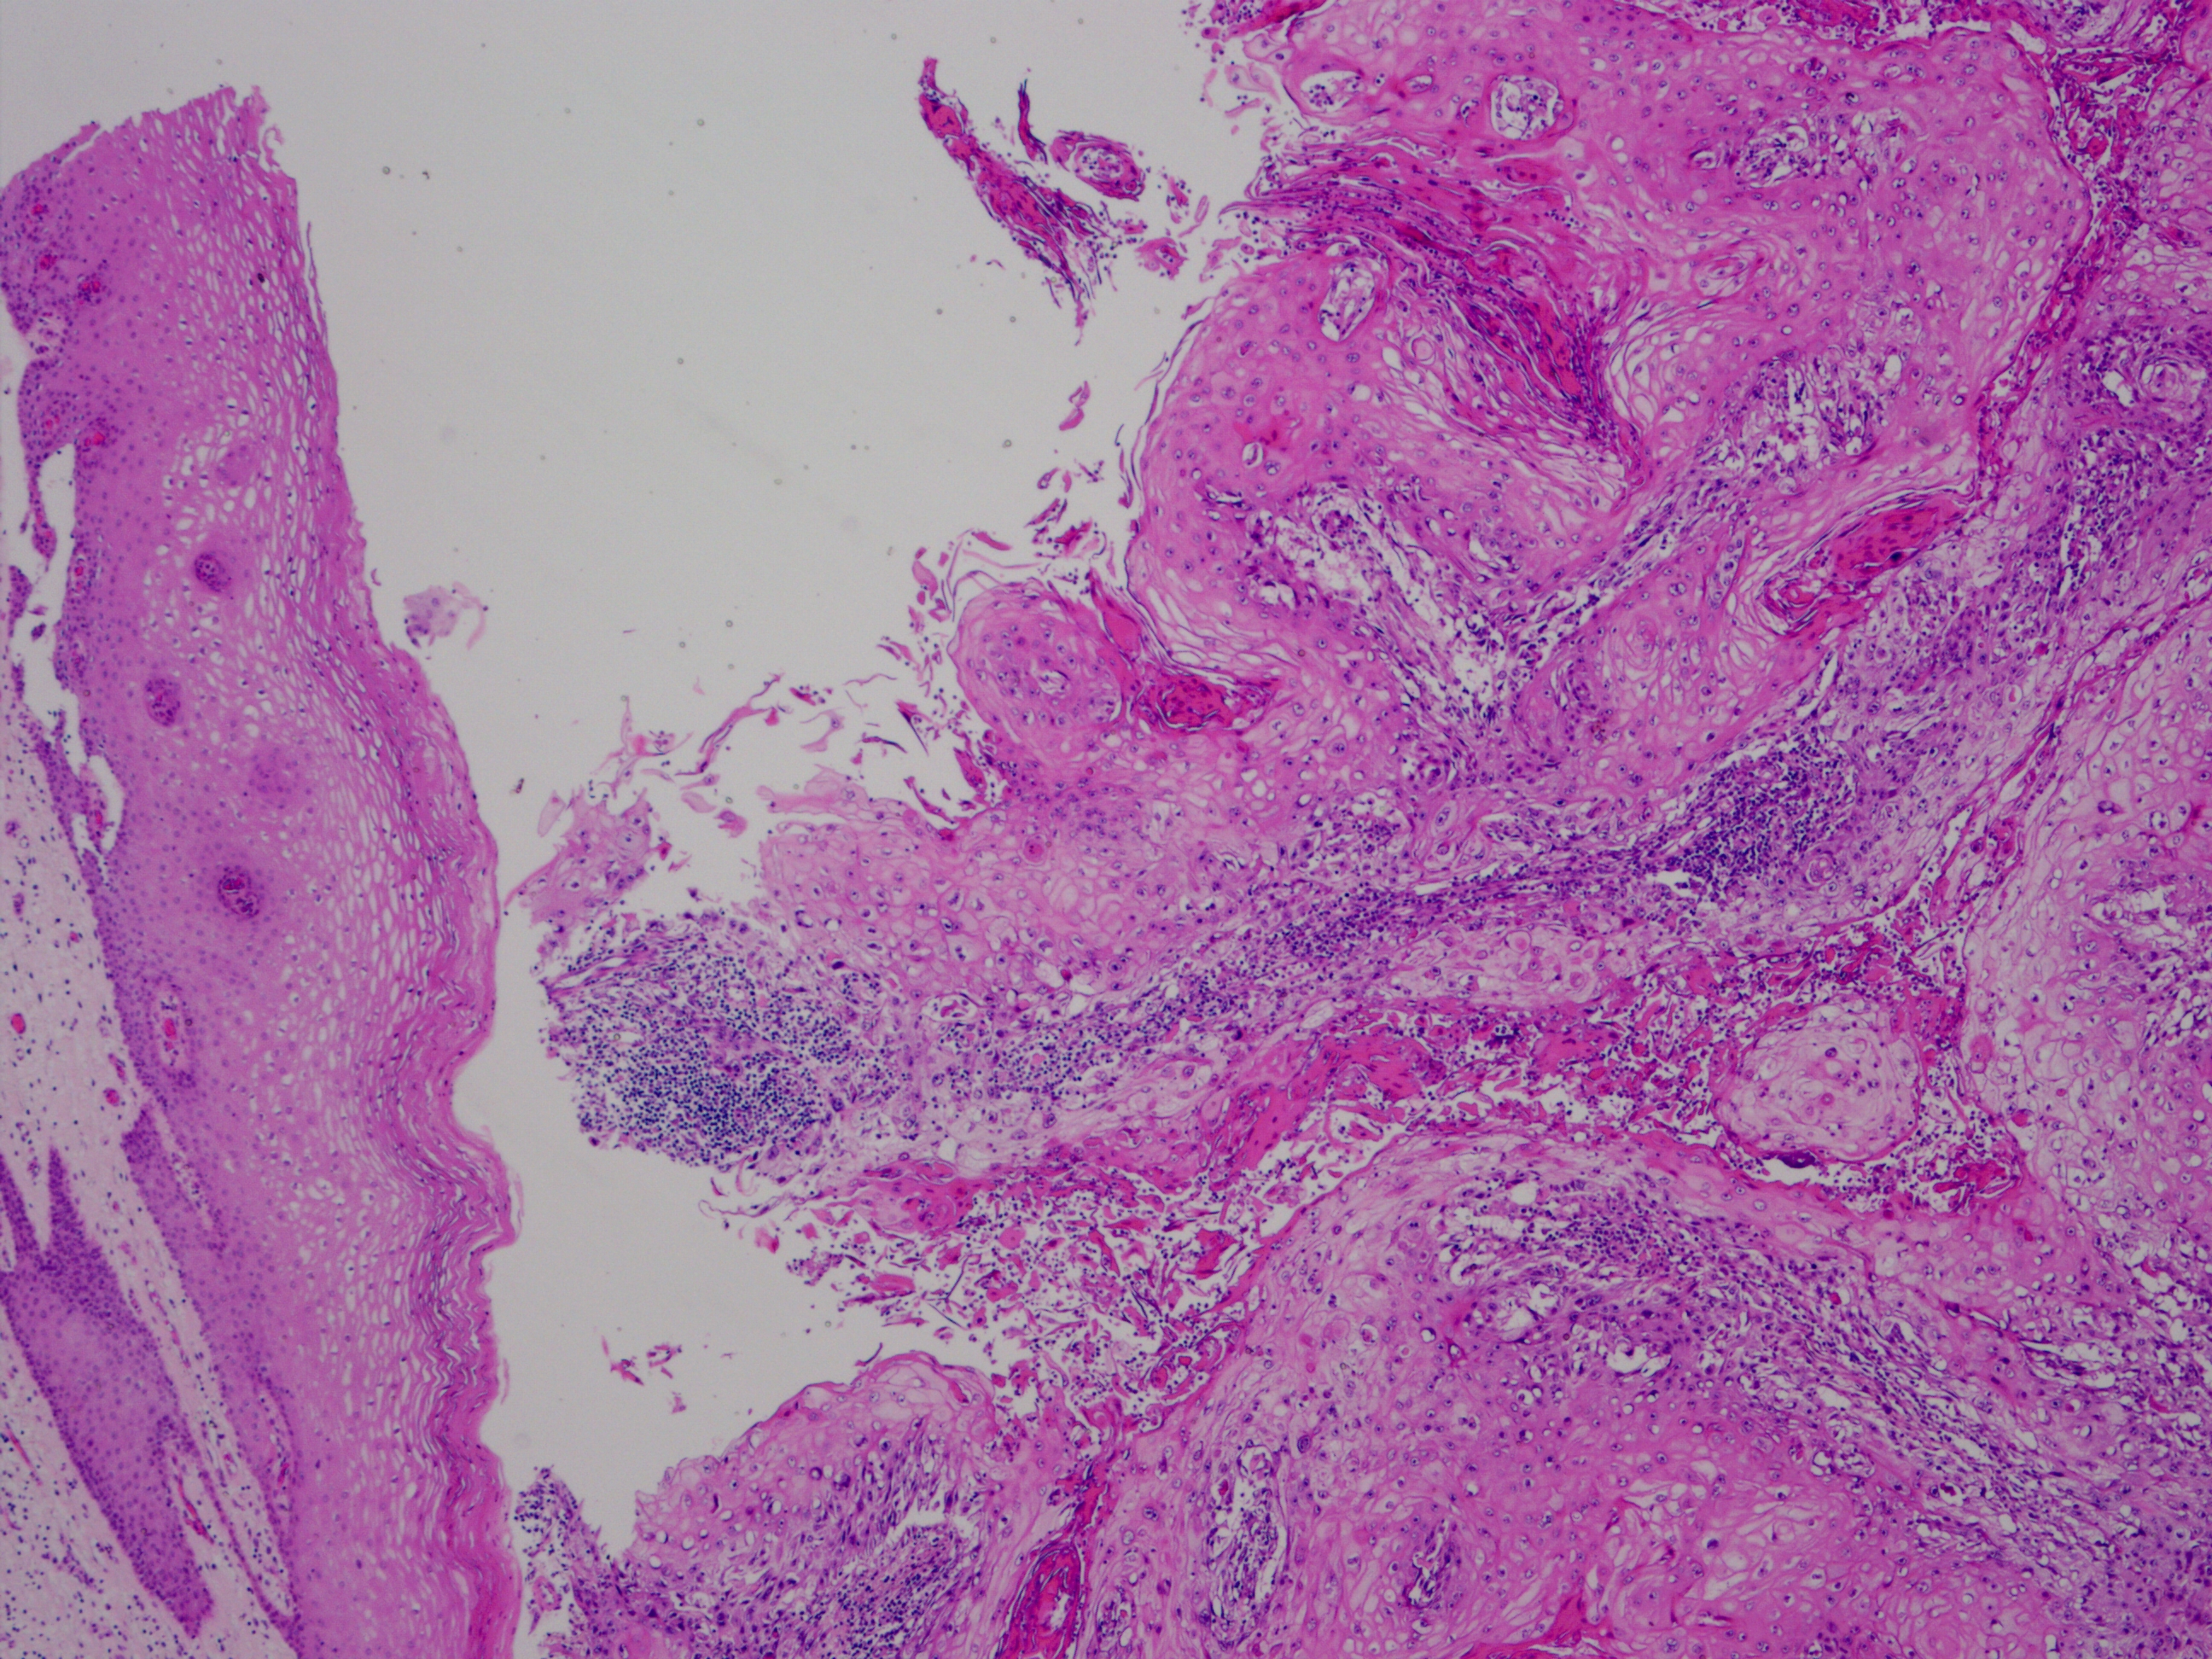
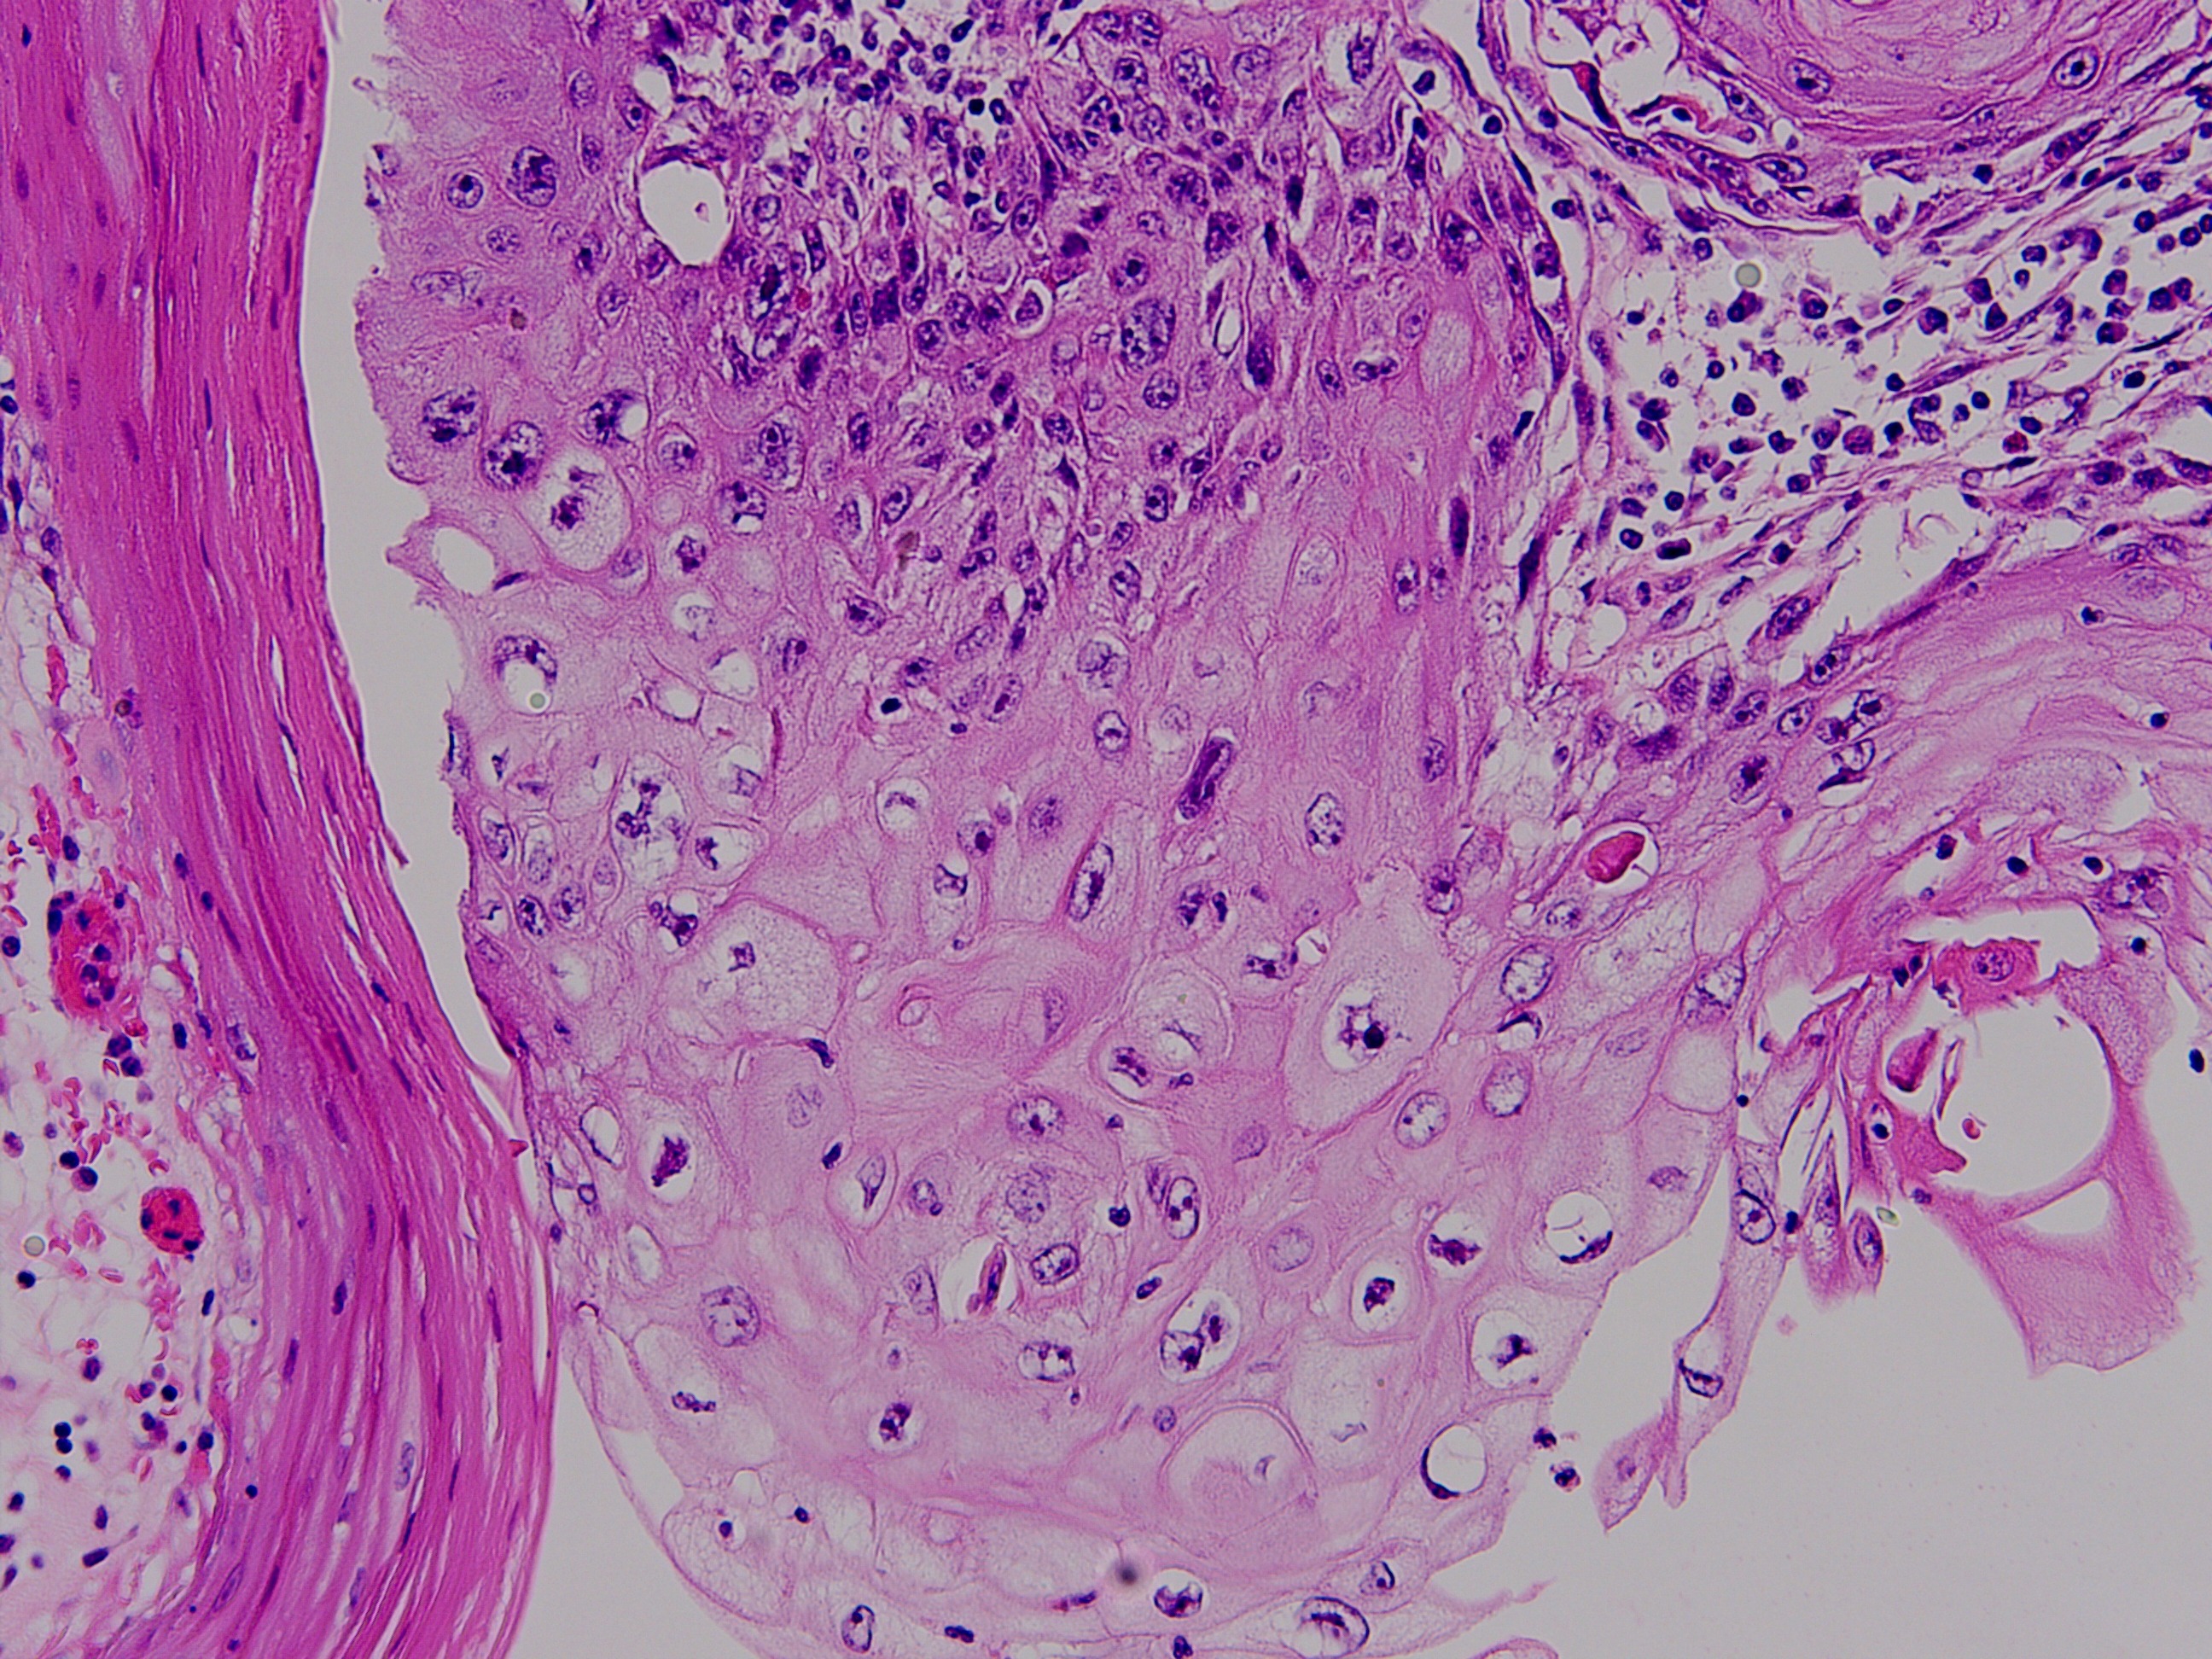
Figure 2. H&E, 20× objective.
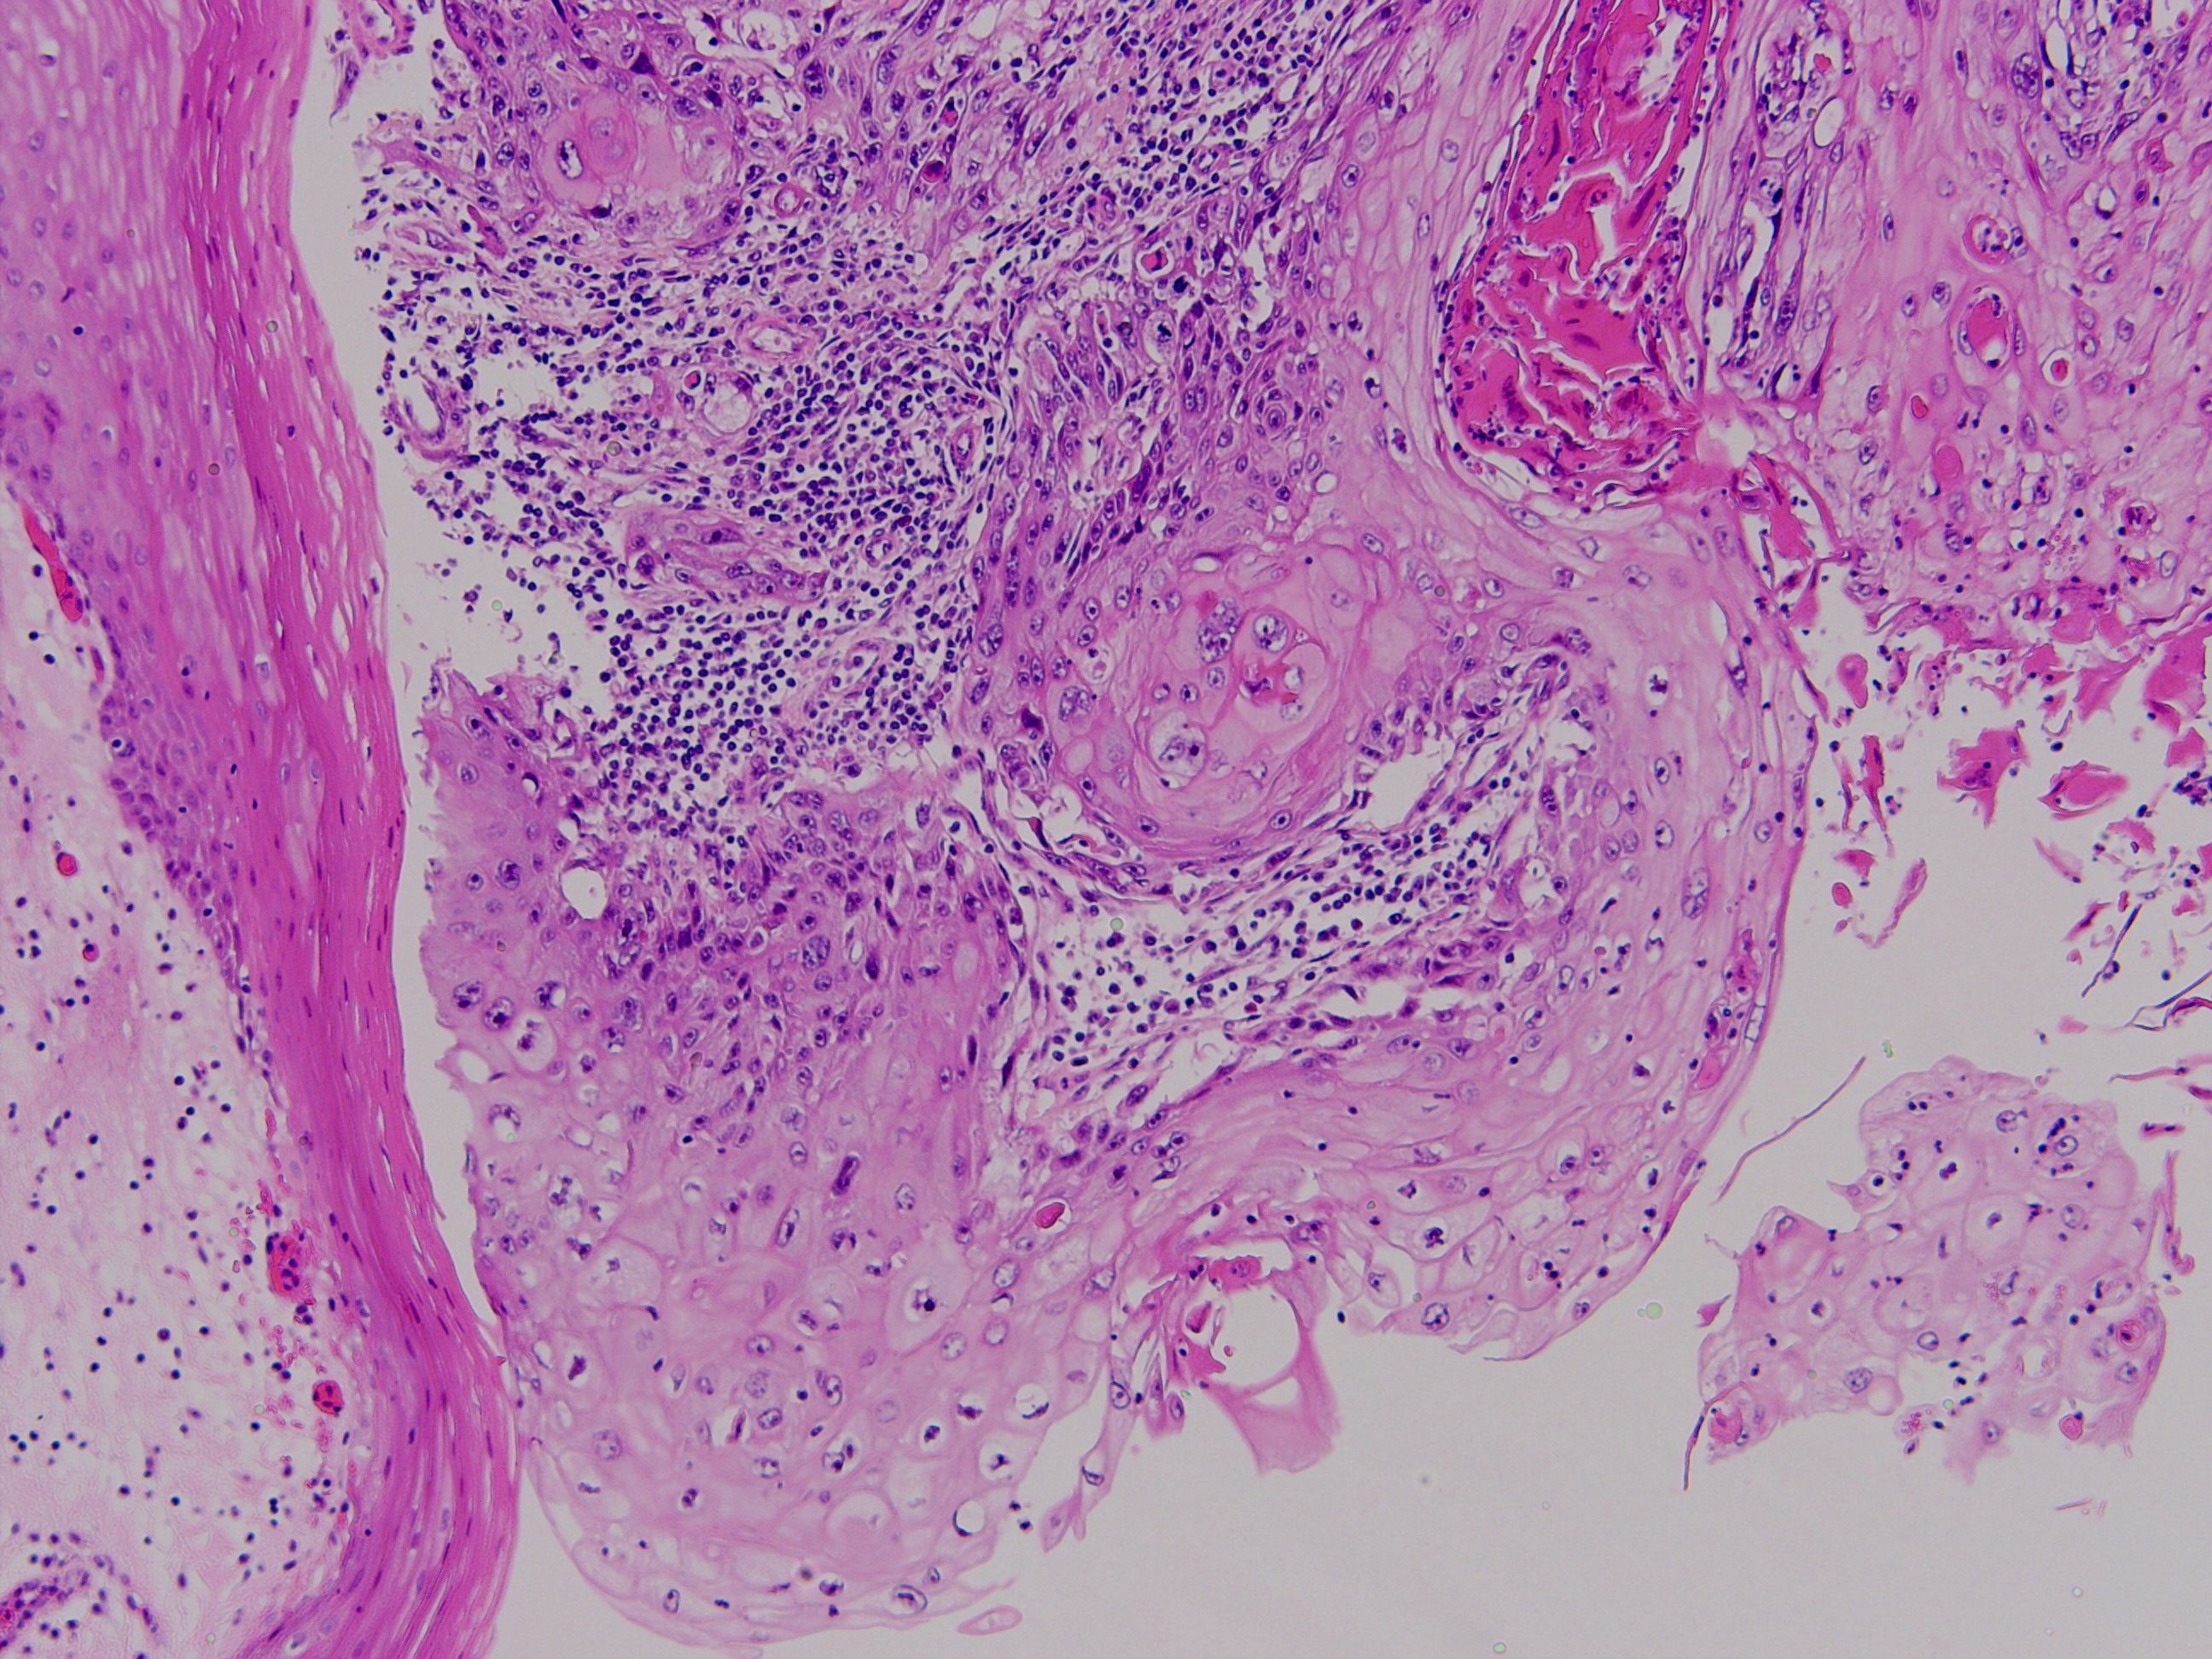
Figure 3. H&E, 10× objective.
H&E-stained tissue from a patient who had surgery for a lesion of the gingiva or jaw. The photos show the lesion.
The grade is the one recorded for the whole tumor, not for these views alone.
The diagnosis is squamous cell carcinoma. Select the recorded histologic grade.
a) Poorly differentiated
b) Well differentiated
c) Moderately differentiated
Answer: a) Poorly differentiated.